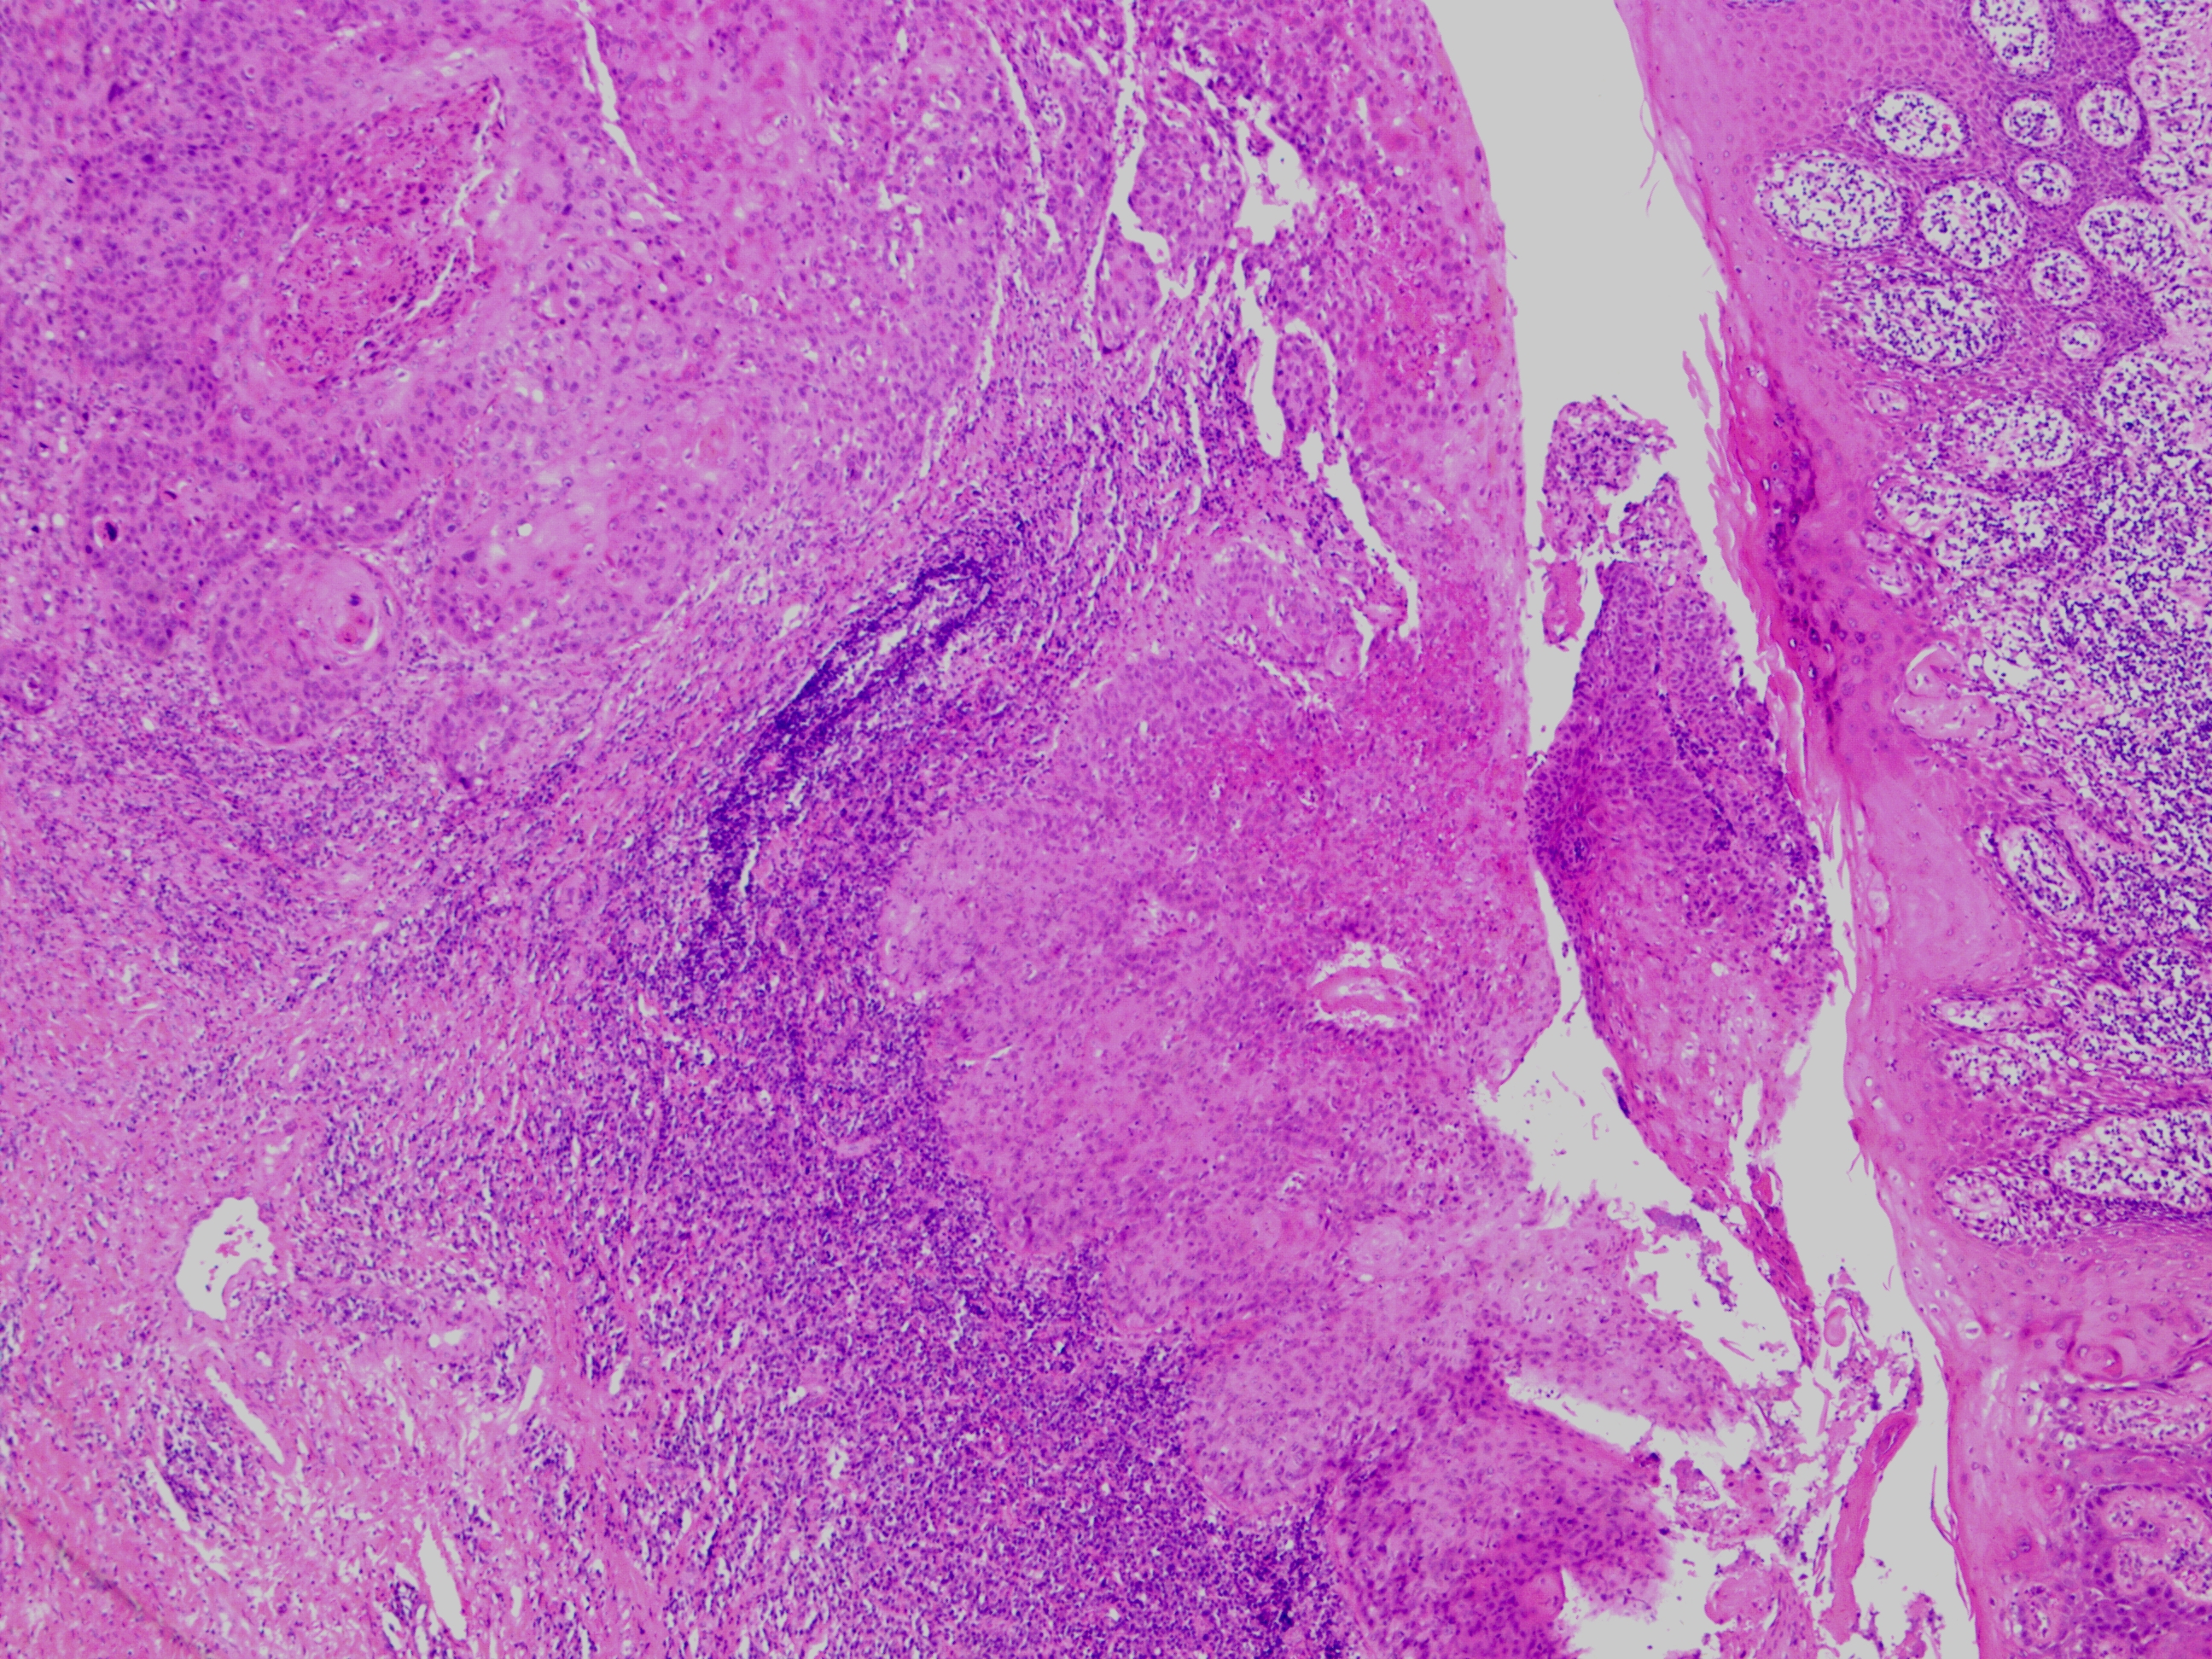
(H&E, original magnification ×40)
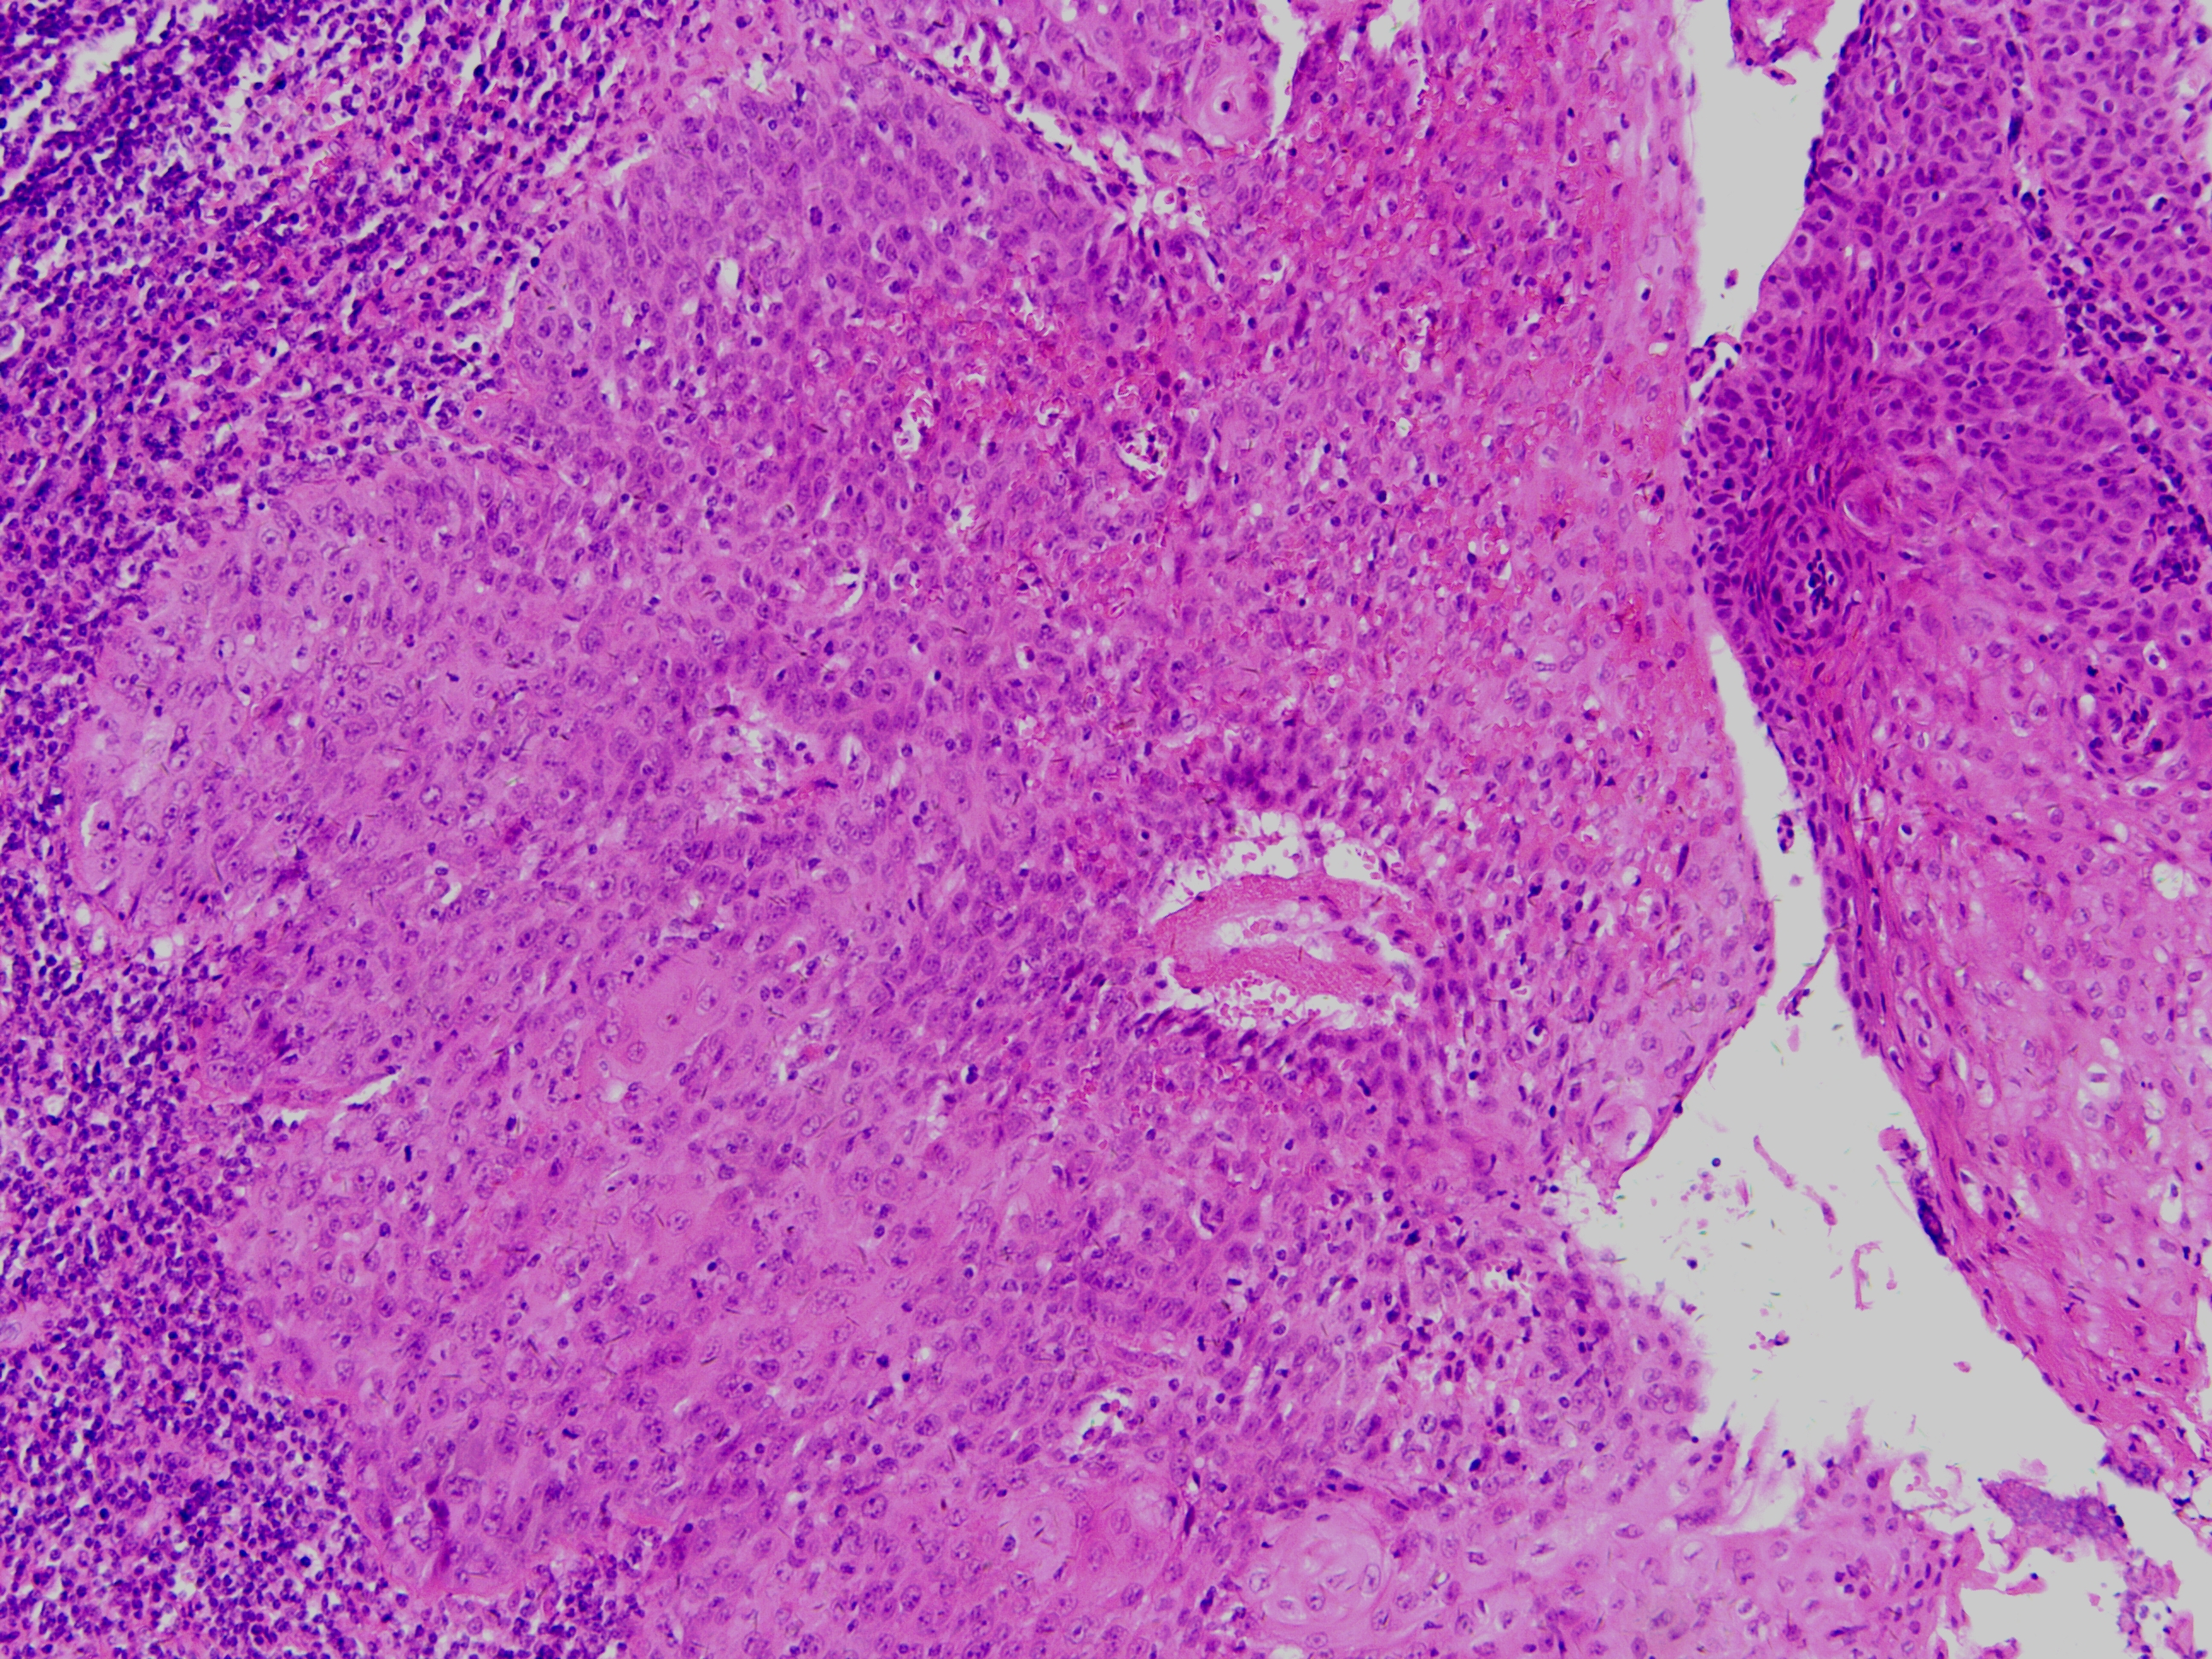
(H&E, original magnification ×100)
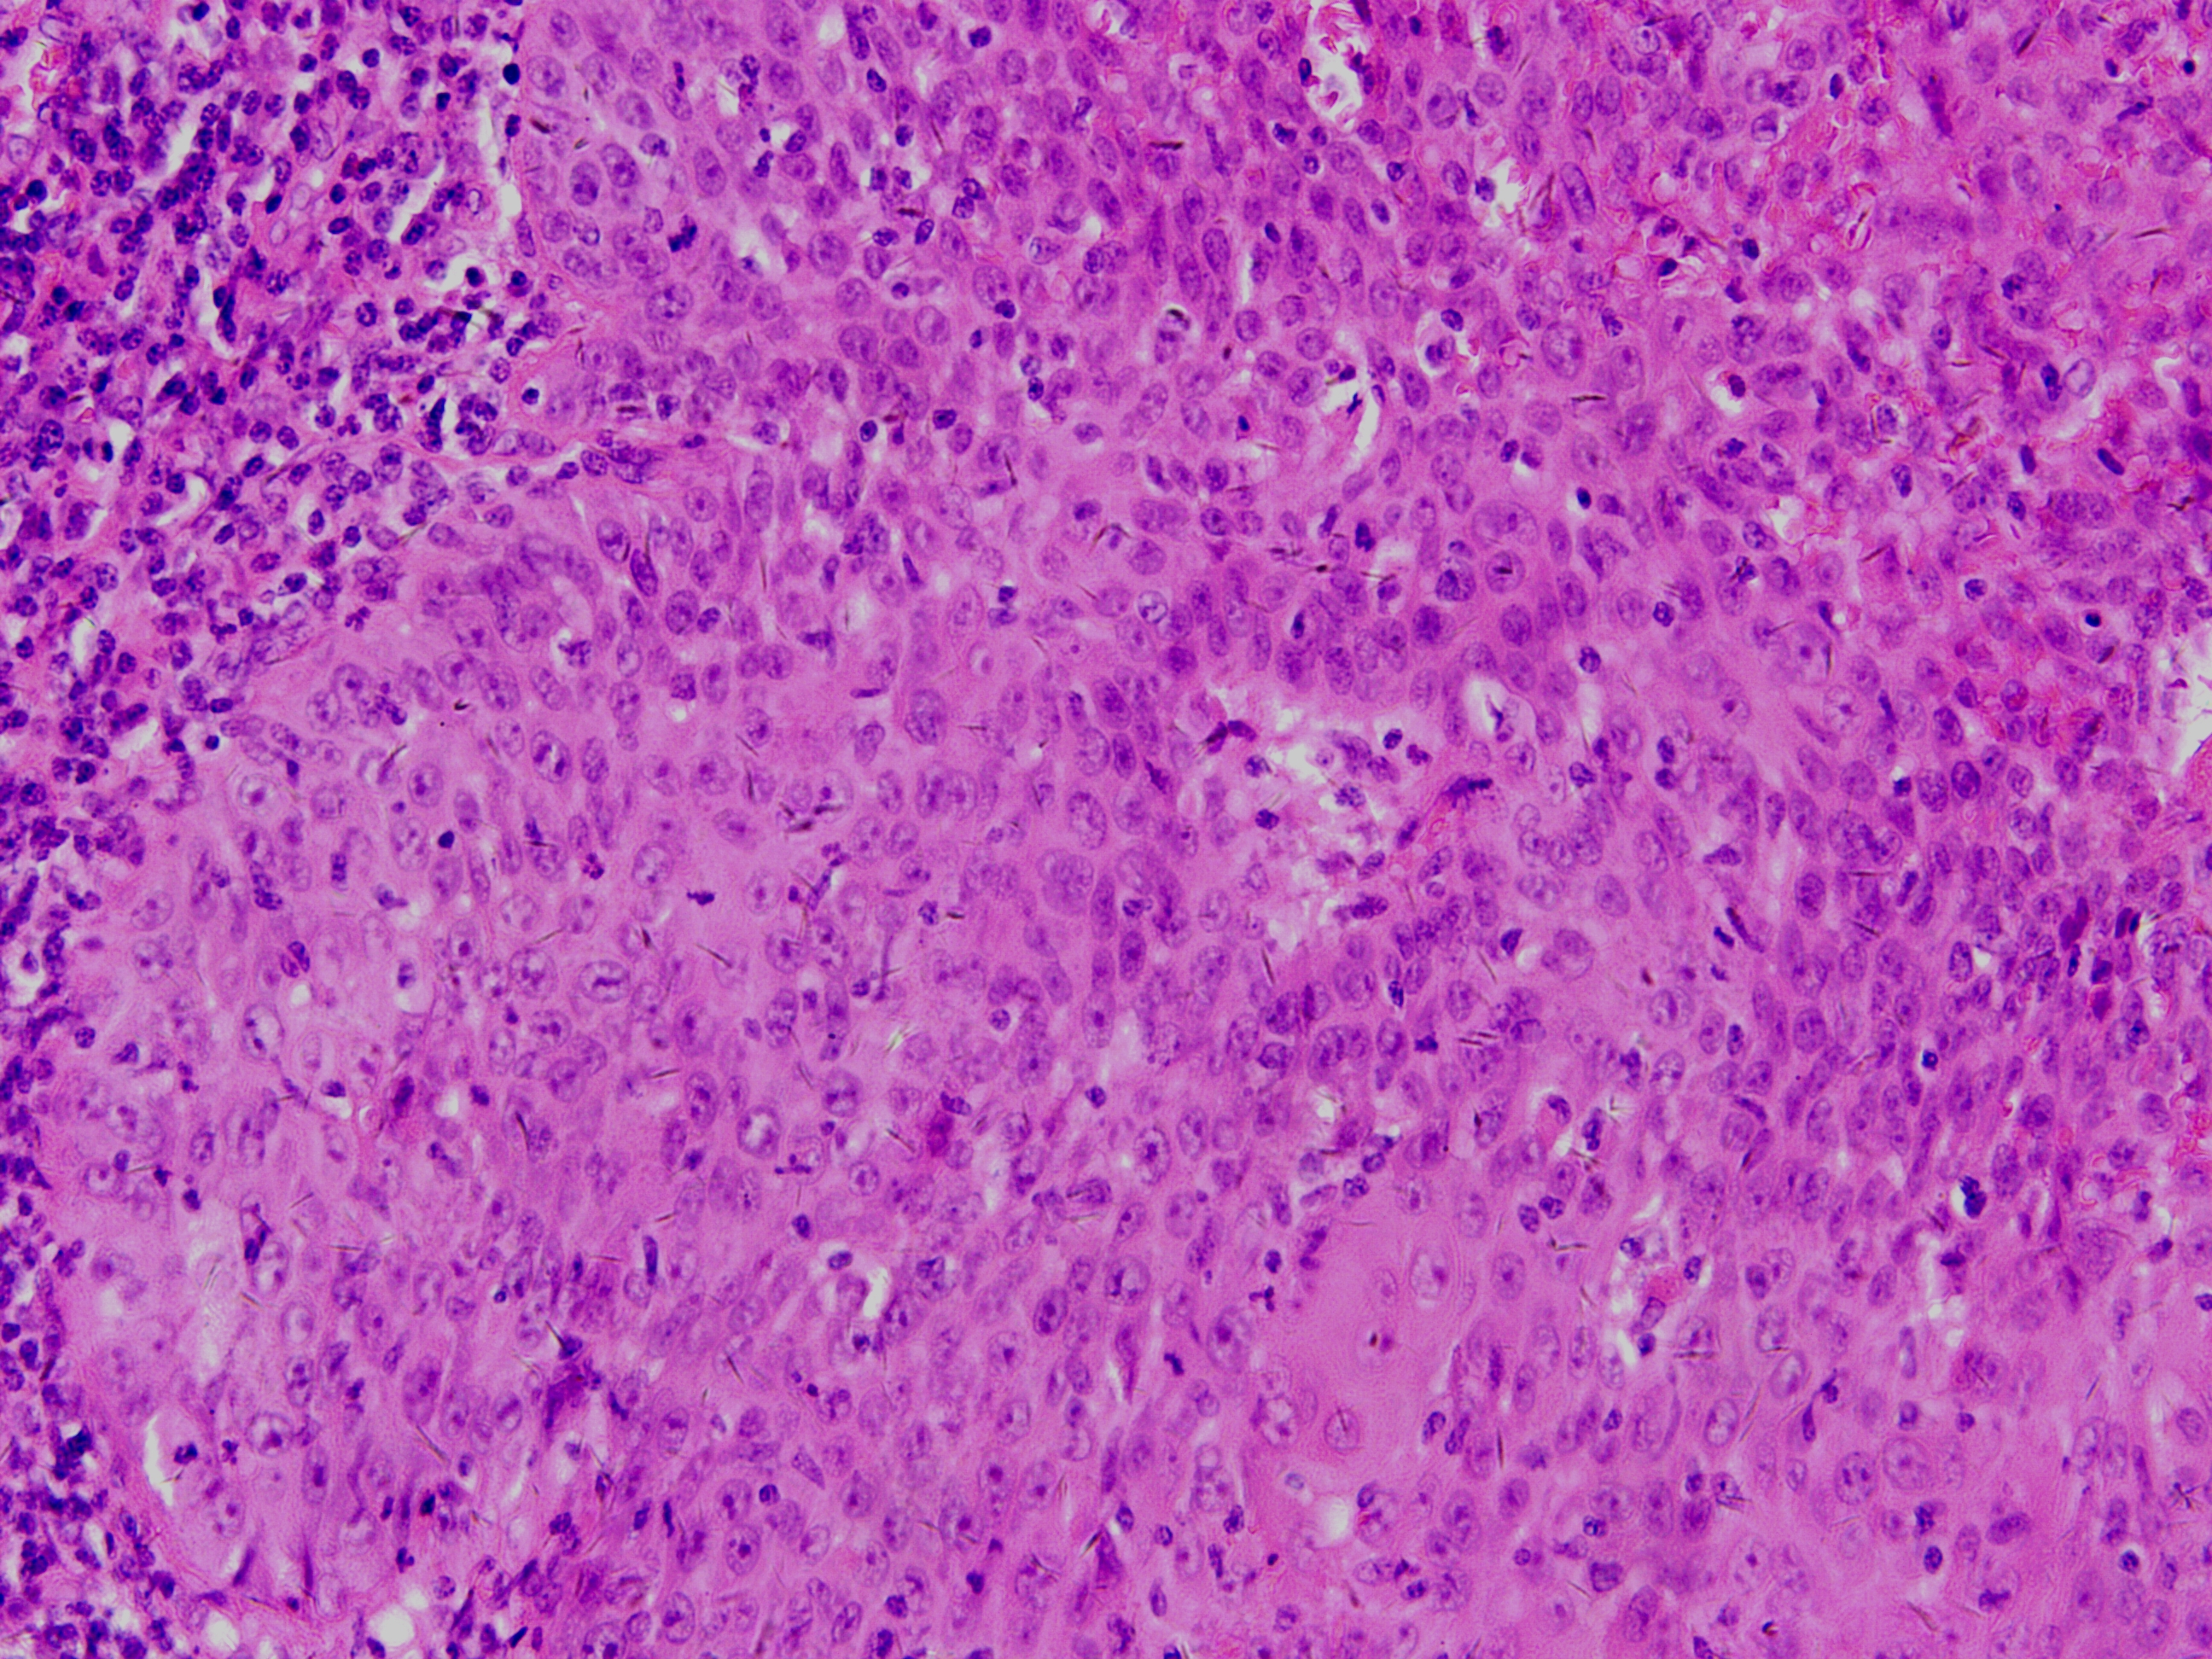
(H&E, original magnification ×200)
Hematoxylin and eosin section from the gingiva or jaw, with the lesion photographed through the microscope.
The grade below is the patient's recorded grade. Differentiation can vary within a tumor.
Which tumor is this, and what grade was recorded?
Moderately differentiated oral squamous cell carcinoma.